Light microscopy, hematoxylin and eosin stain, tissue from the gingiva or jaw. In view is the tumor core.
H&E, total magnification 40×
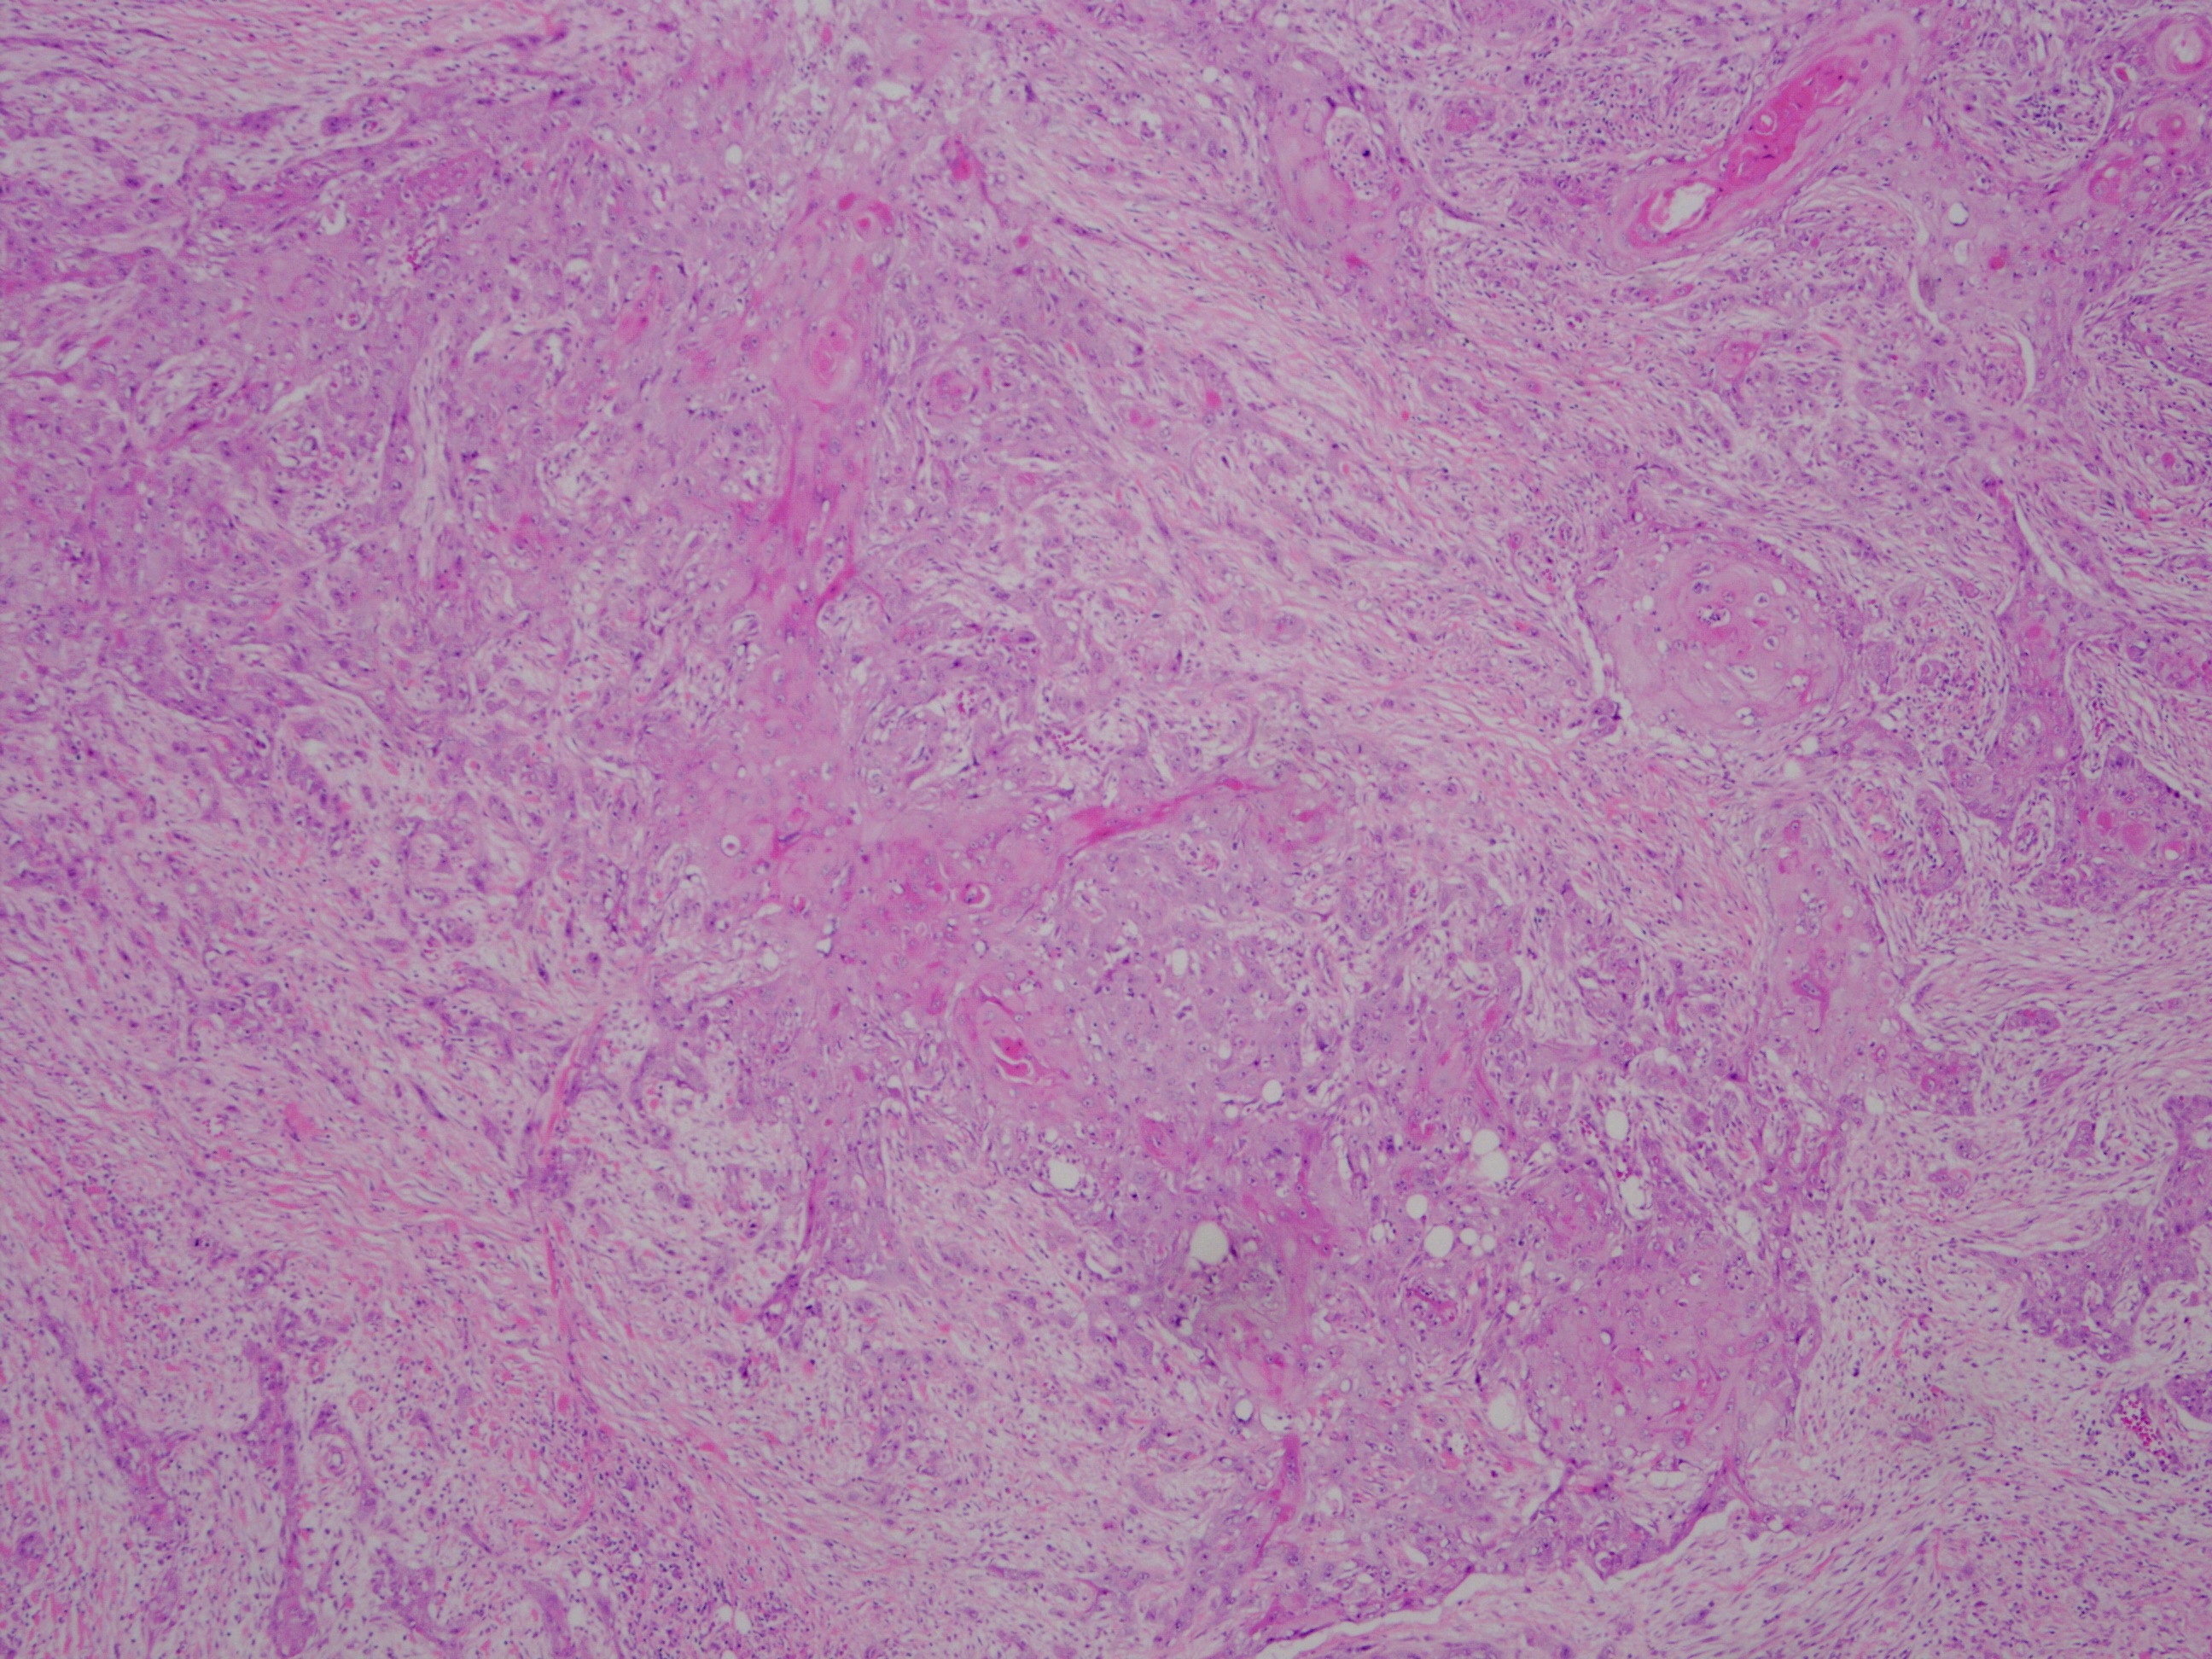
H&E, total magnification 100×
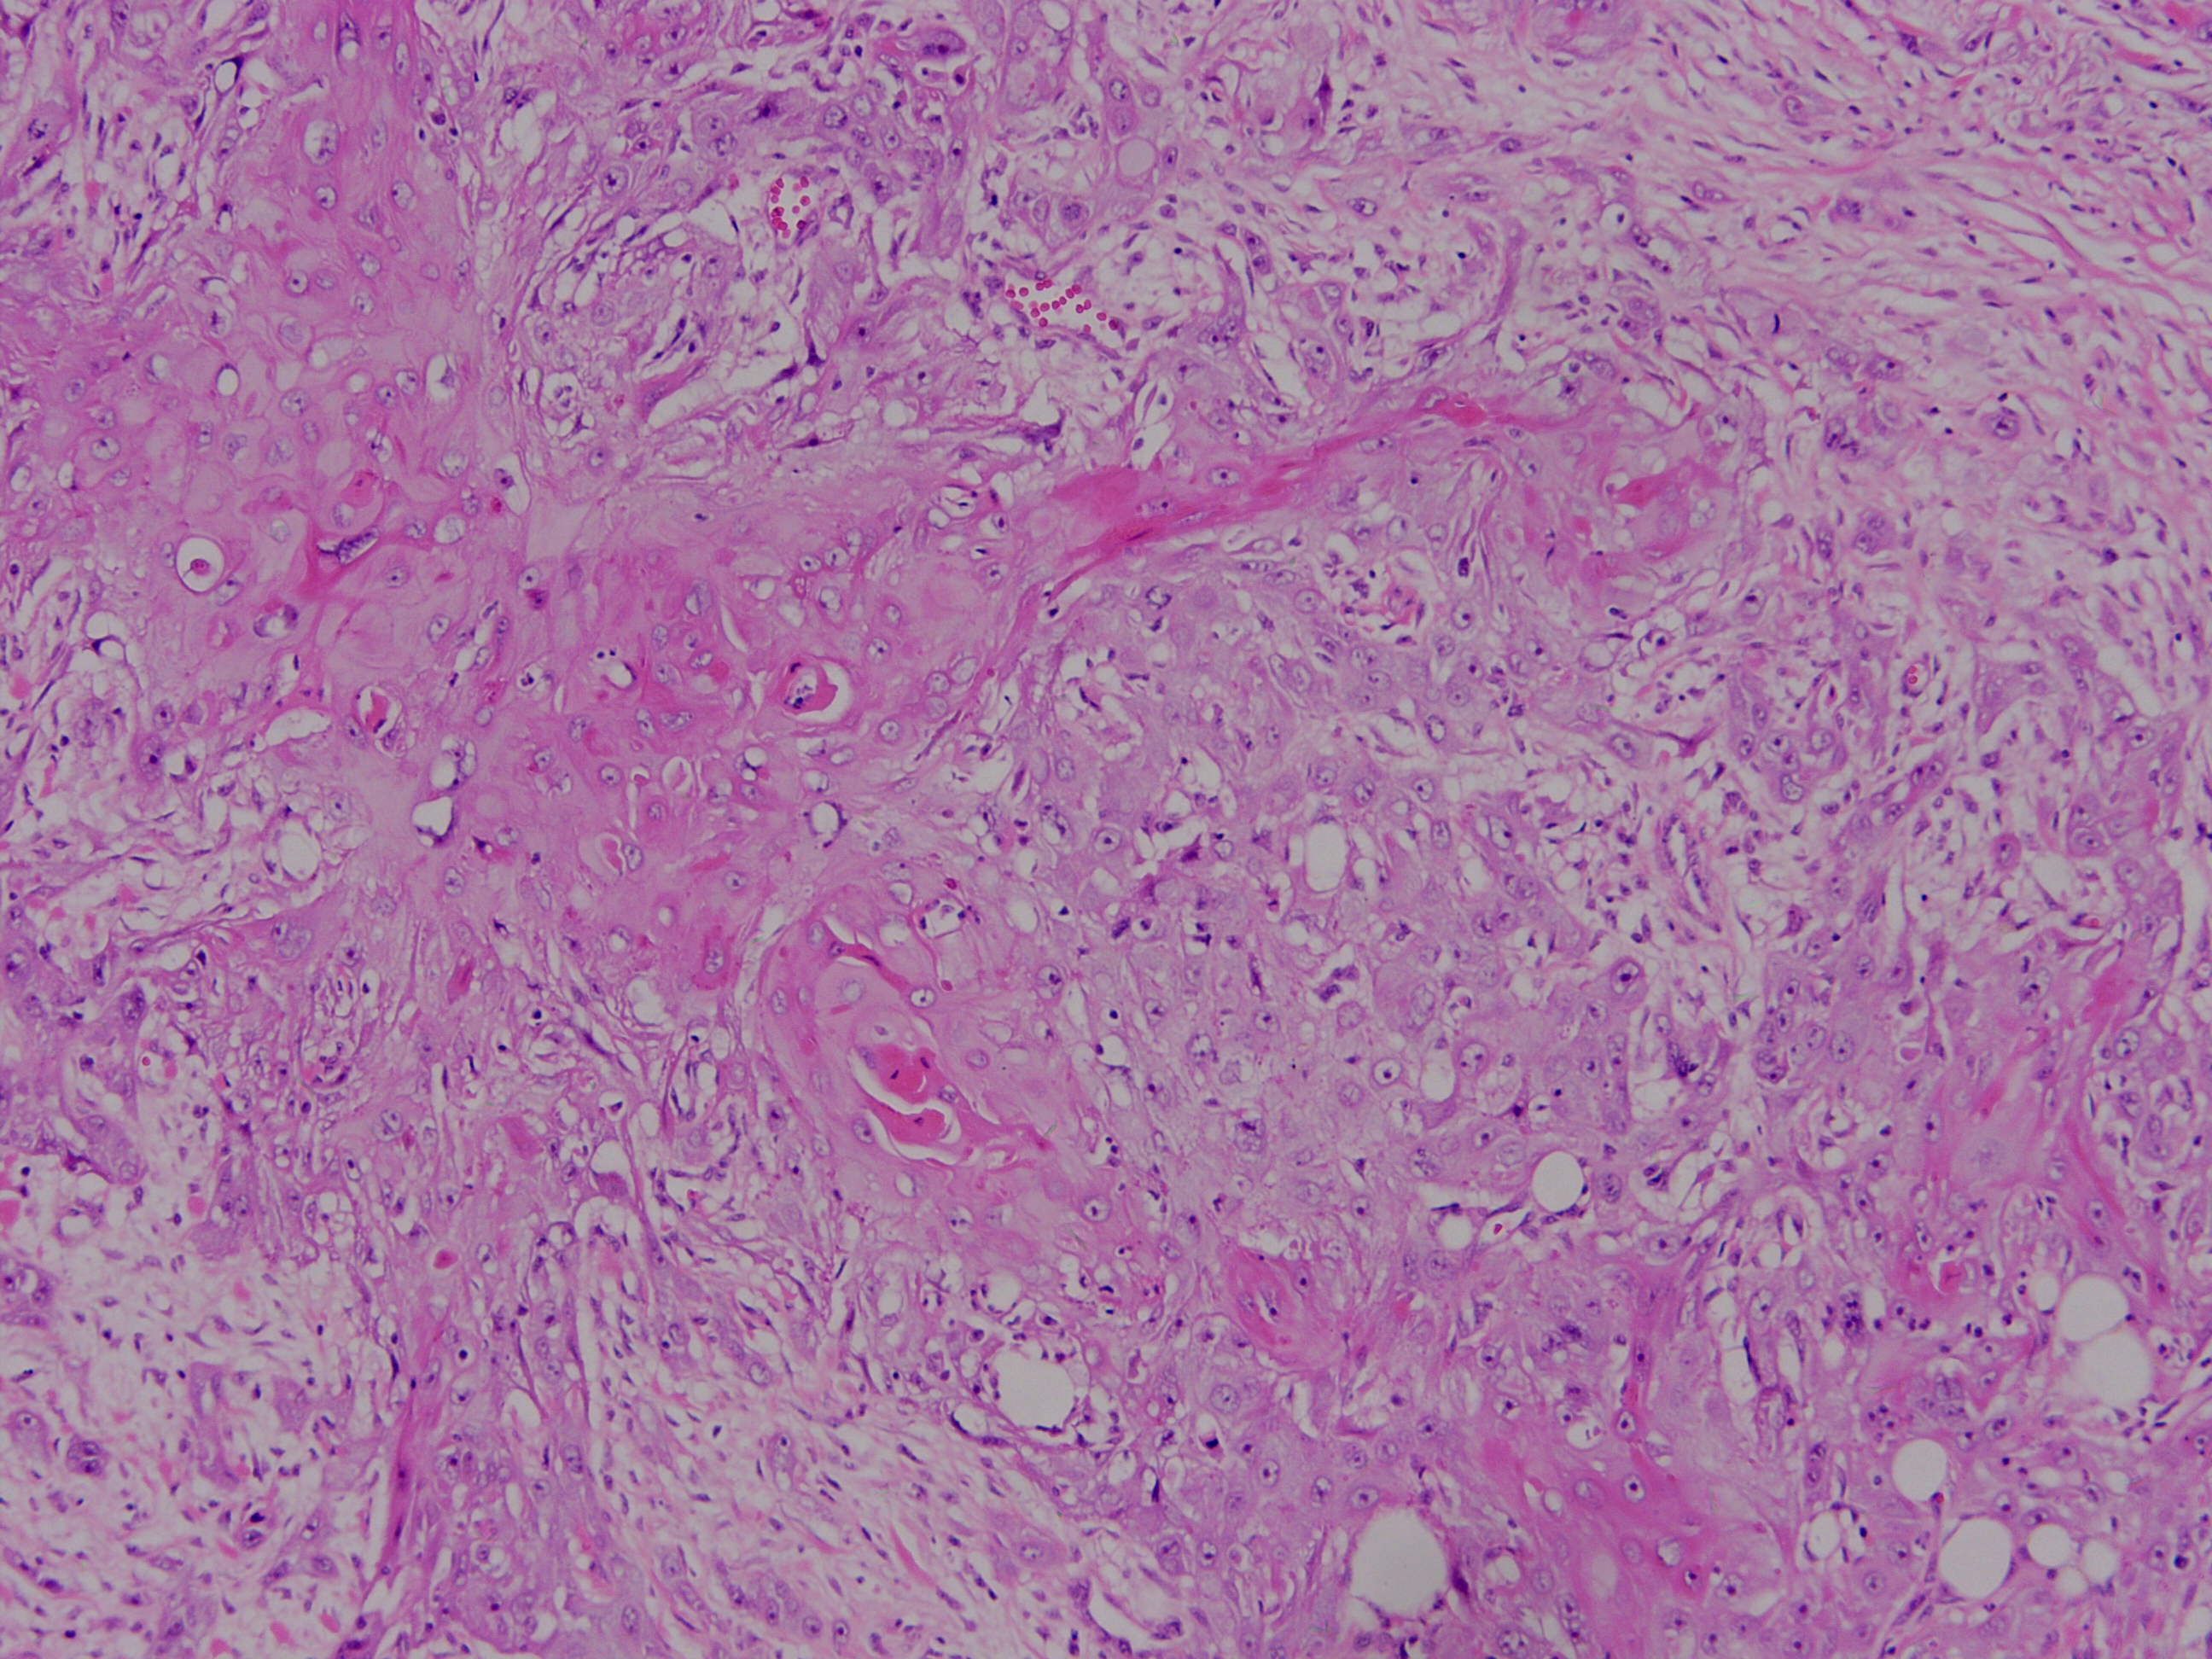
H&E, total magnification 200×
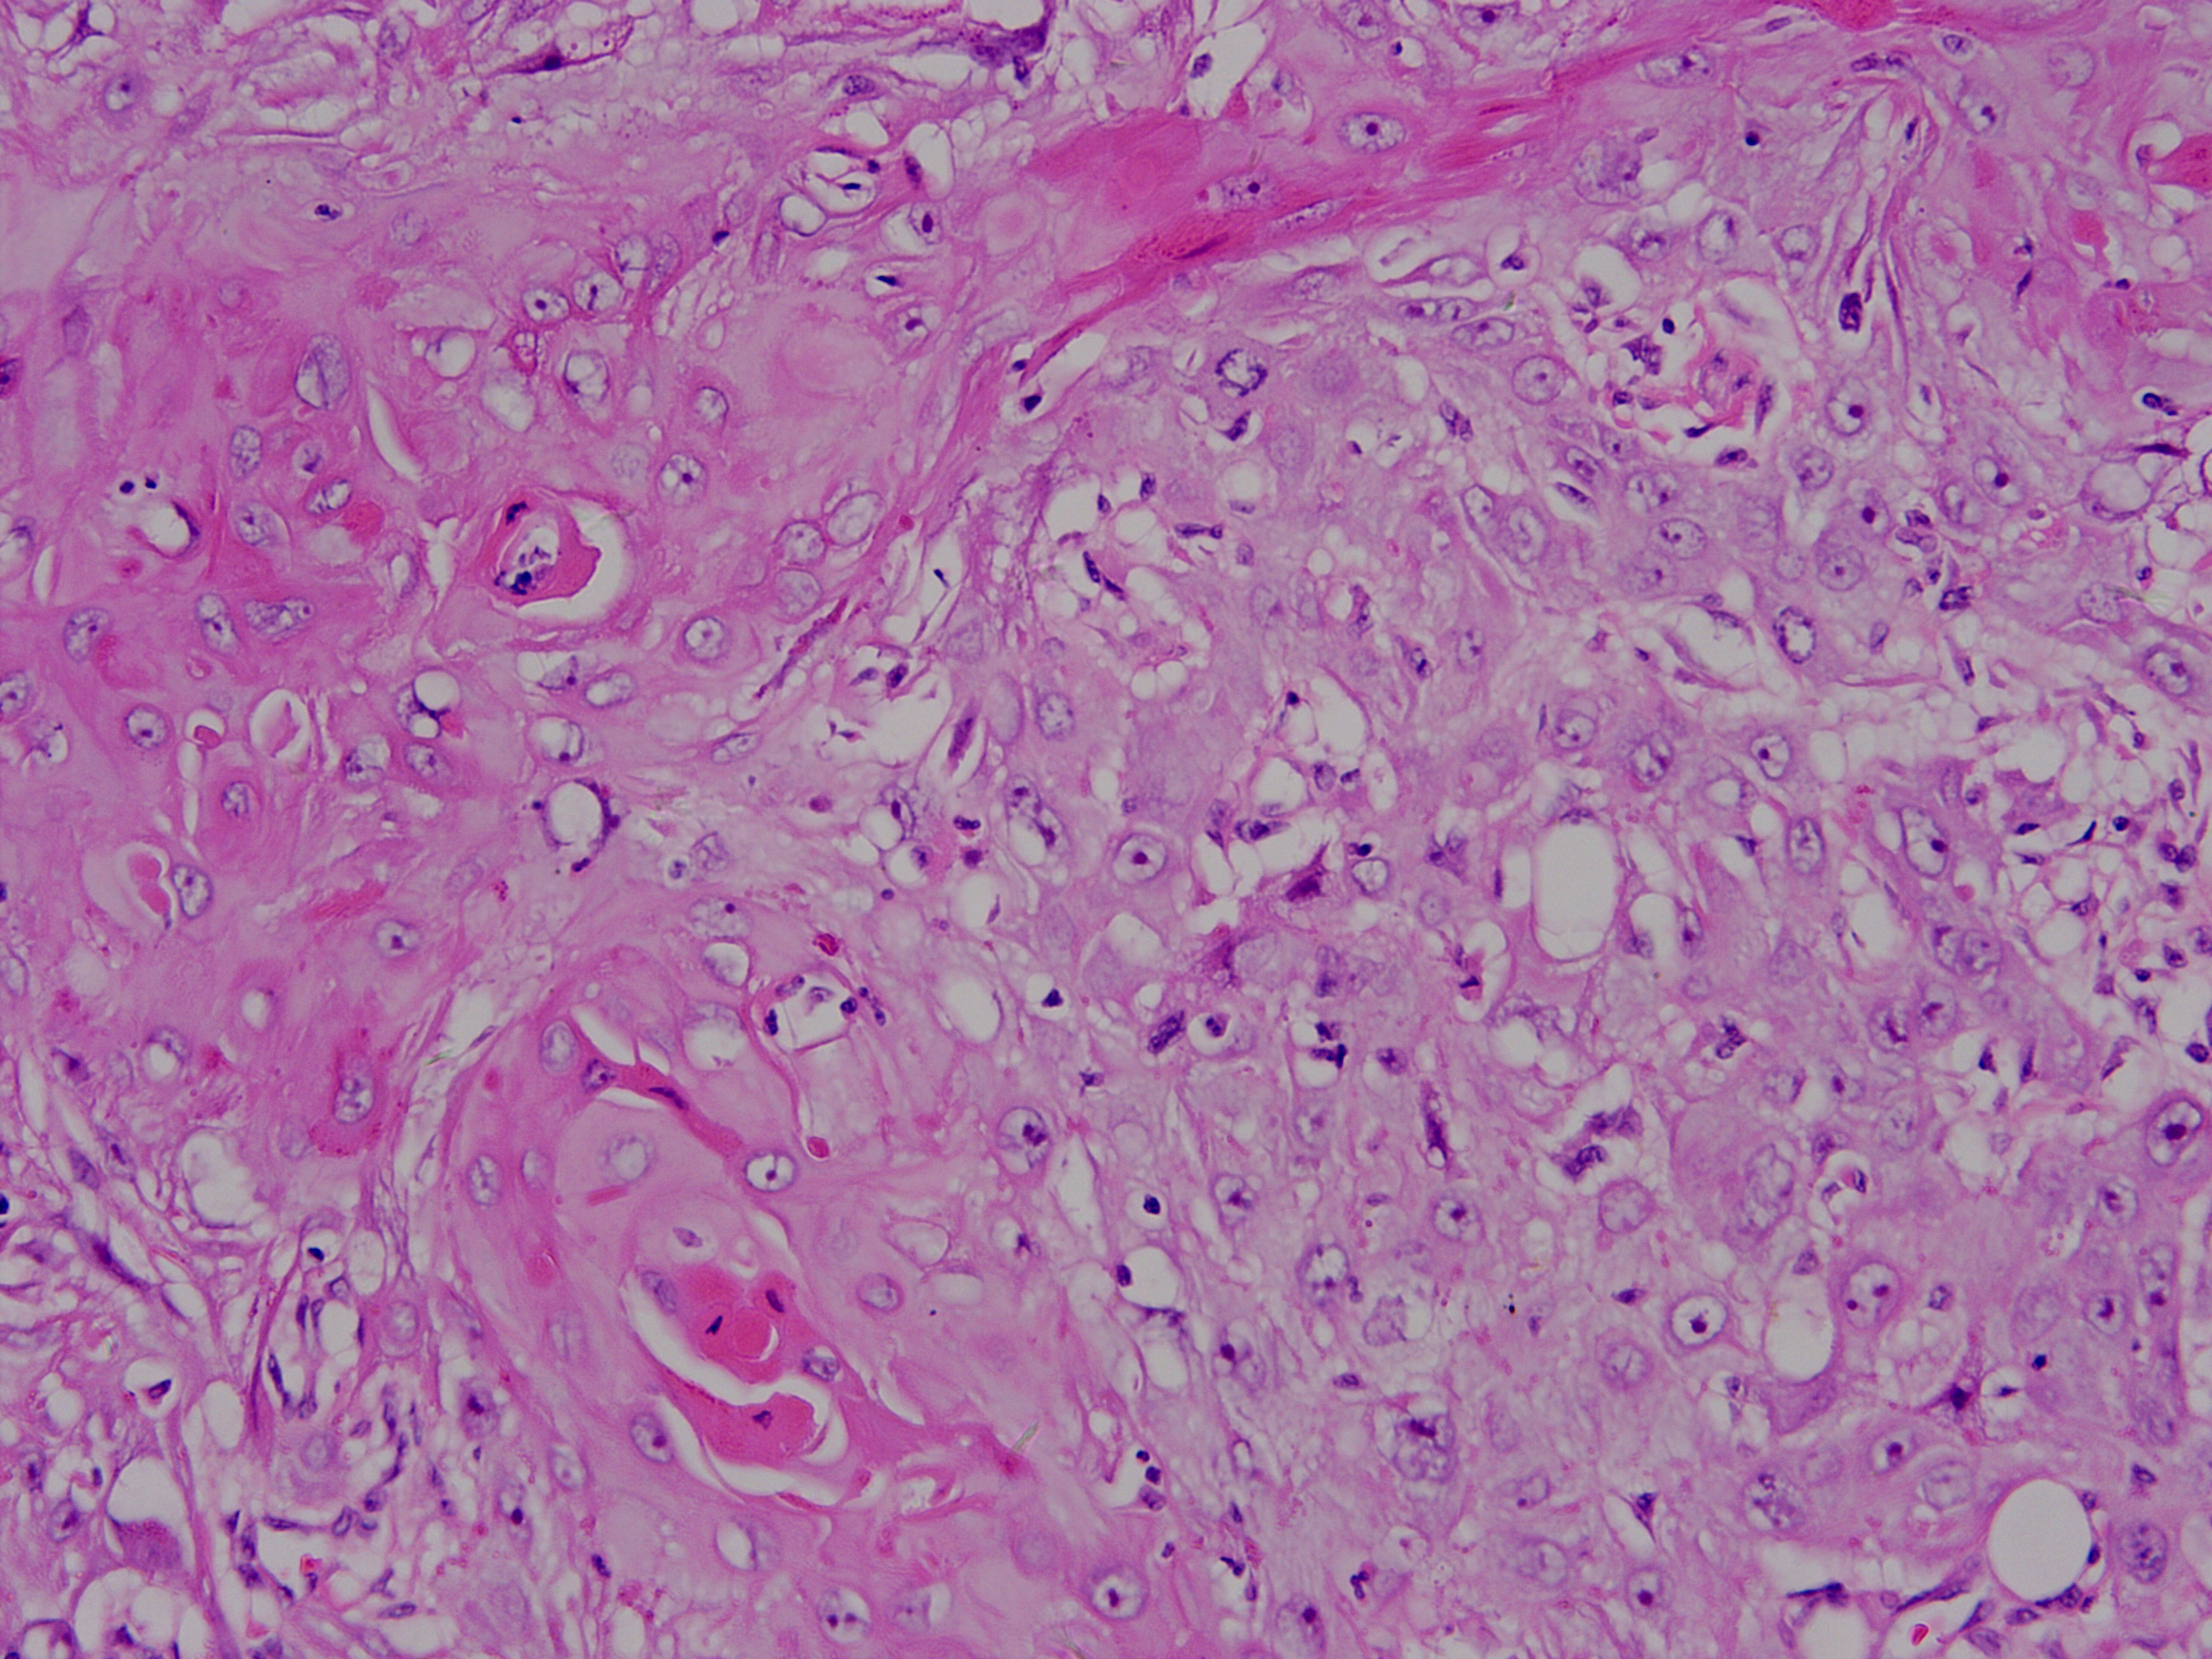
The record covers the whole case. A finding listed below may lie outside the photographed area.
The tumor was diagnosed as moderately differentiated squamous cell carcinoma (G2). Recorded findings include regional lymph node metastasis. The record does not list vascular invasion or perineural invasion (PNI). The resection margin was recorded as negative.